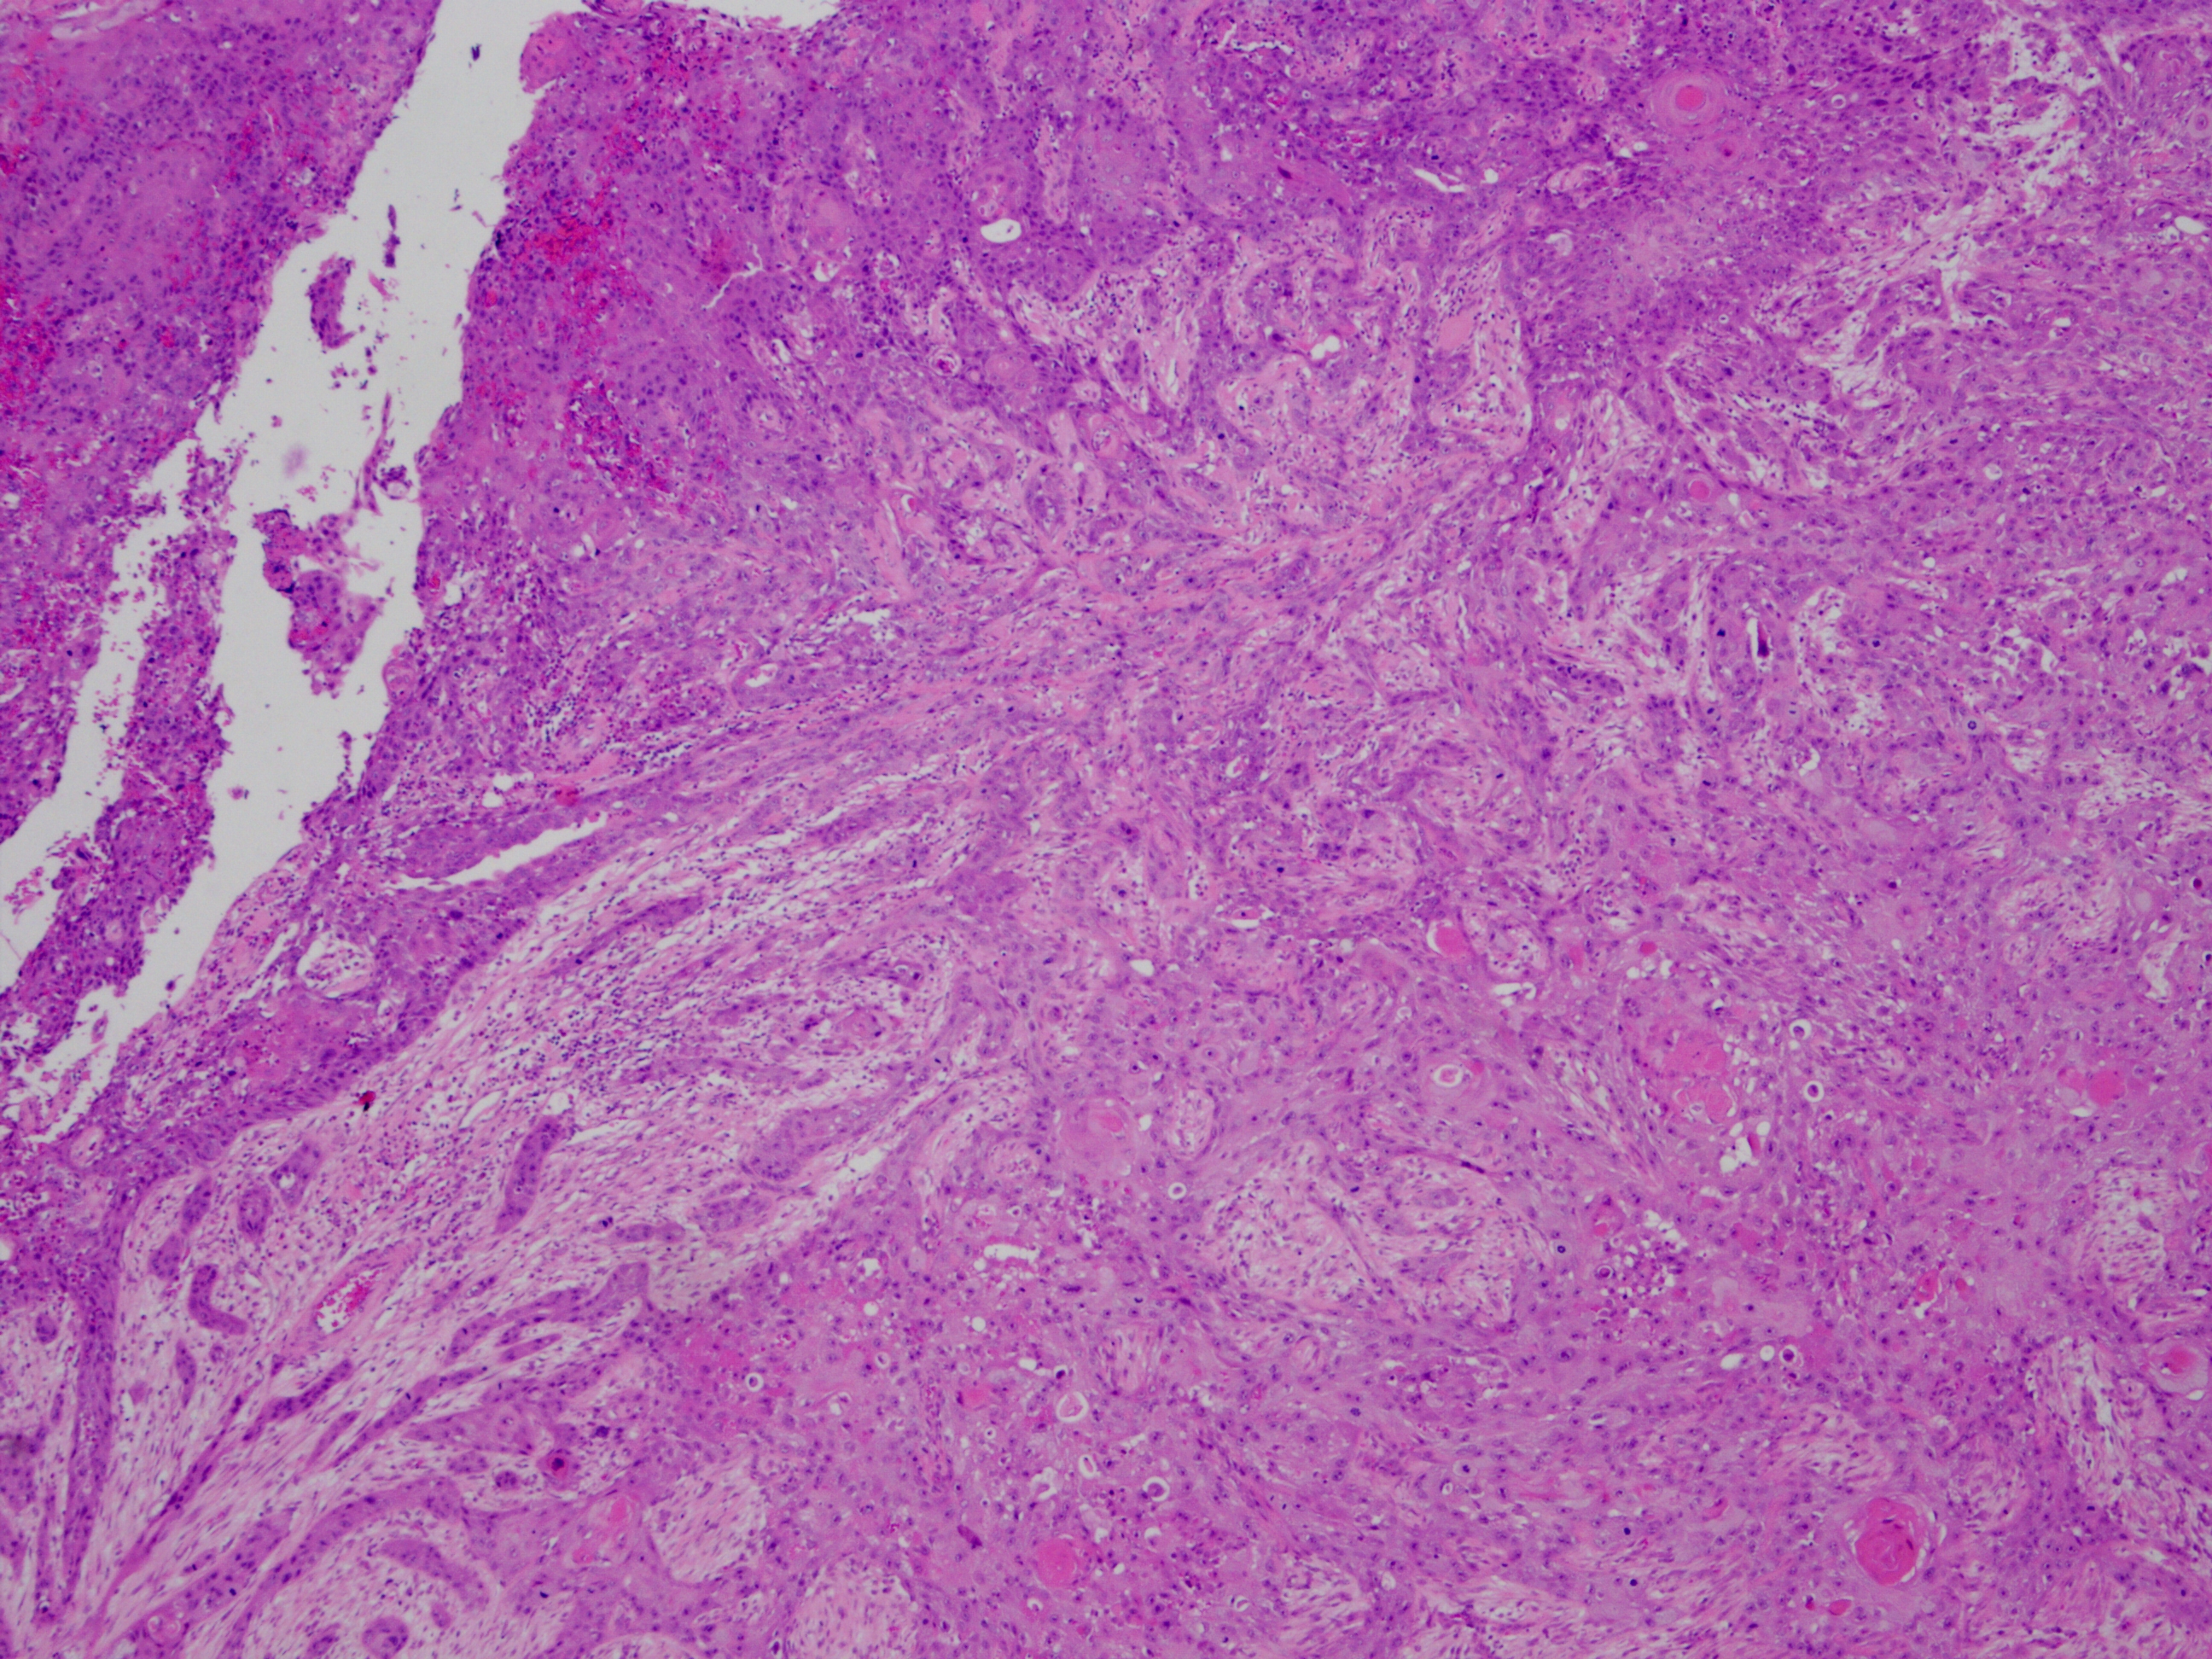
View 1: 4× objective.
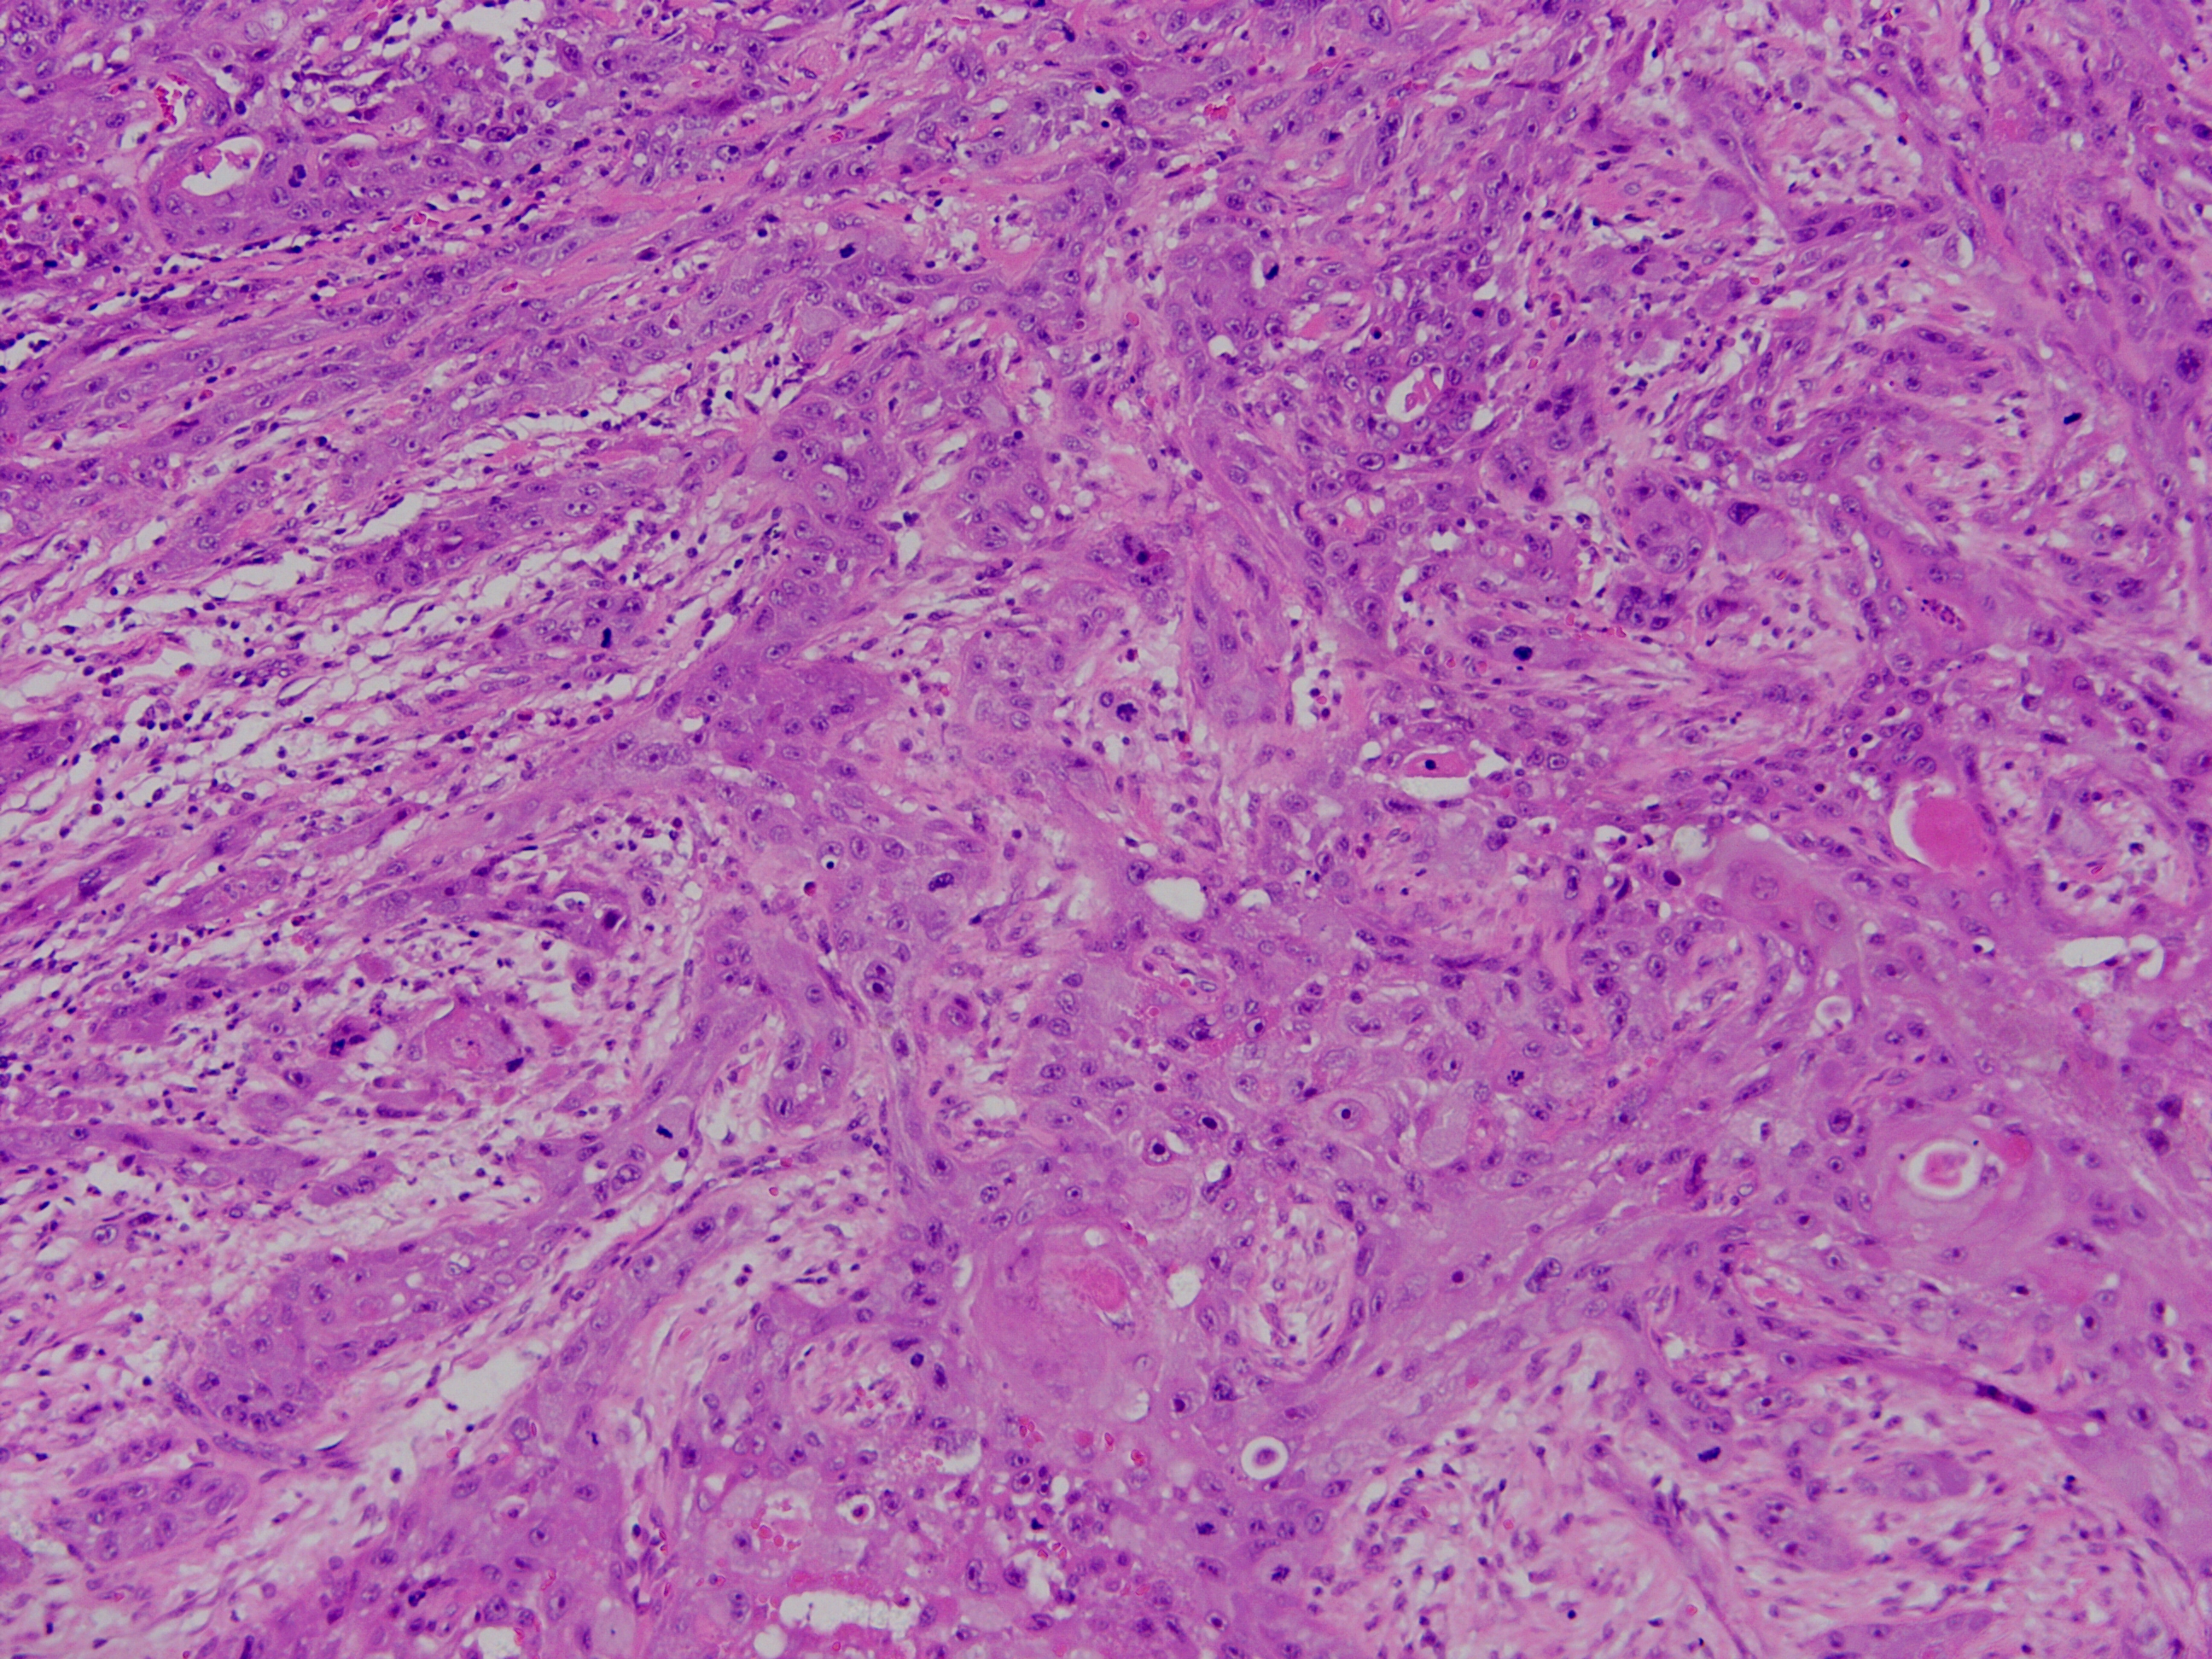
View 2: 10× objective.
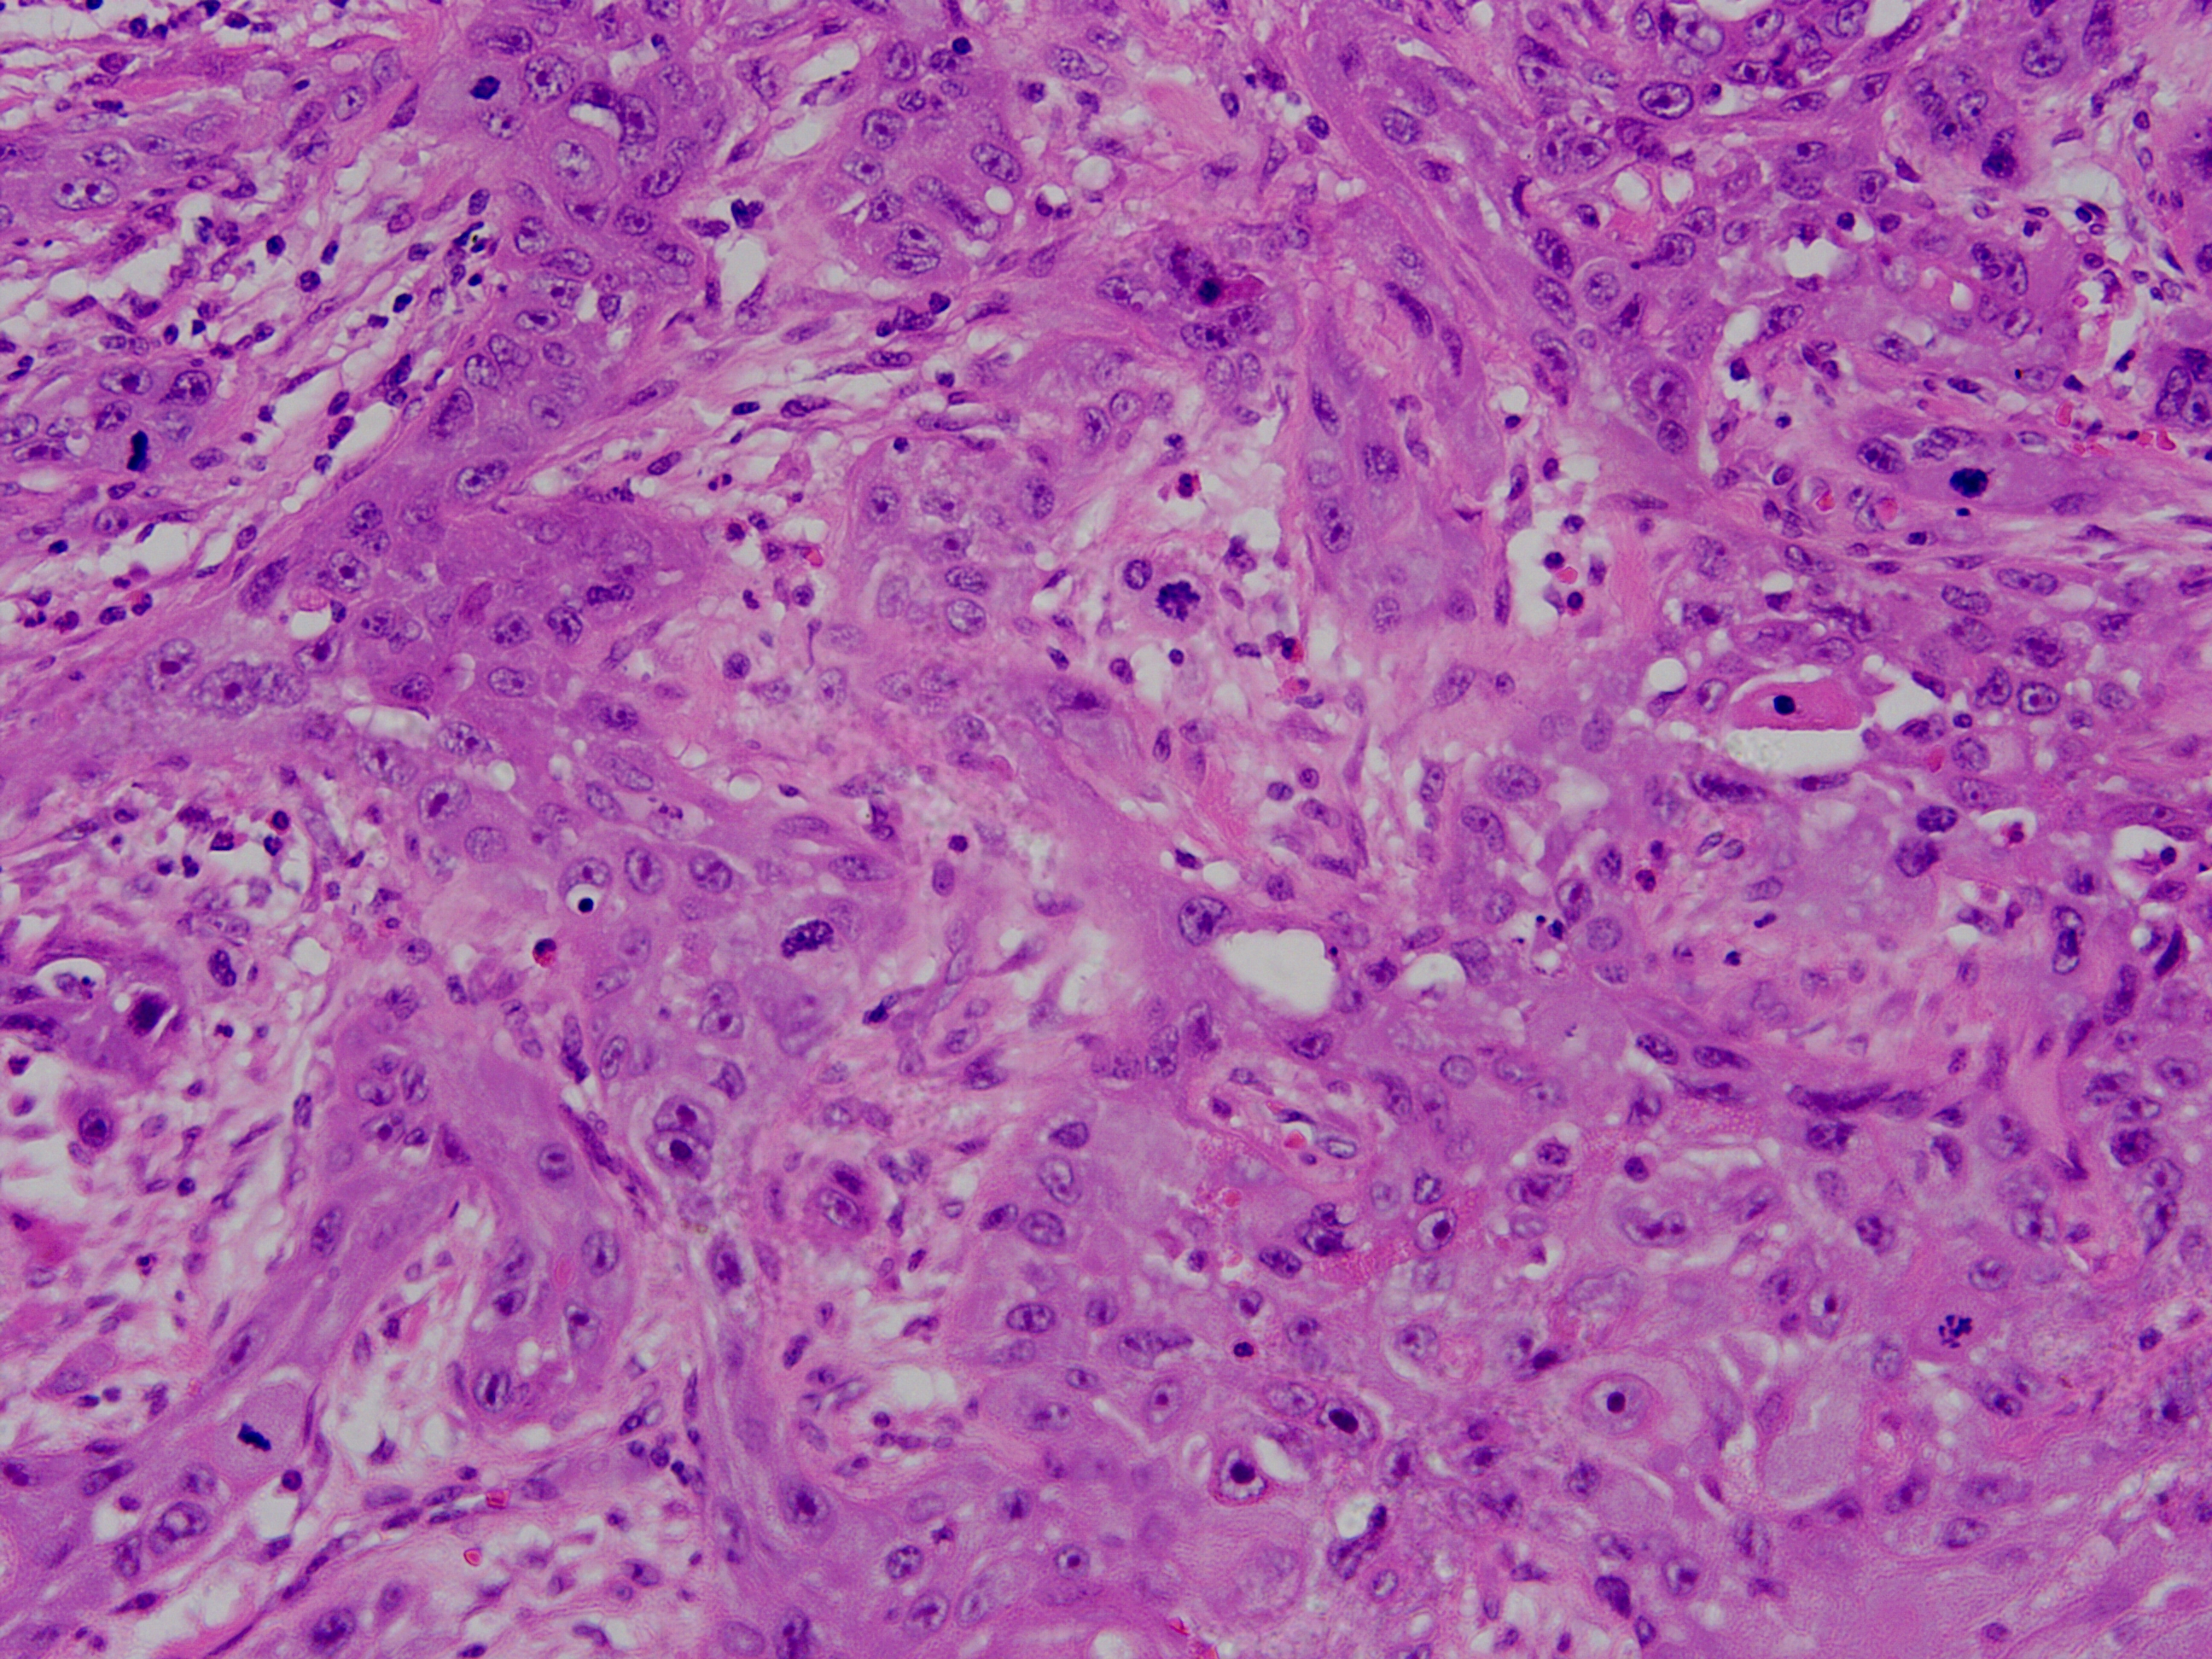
View 3: 20× objective.
Hematoxylin and eosin section from the gingiva or jaw, with the tumor photographed through the microscope.
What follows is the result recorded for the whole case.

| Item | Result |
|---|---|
| Diagnosis | oral squamous cell carcinoma |
| Histologic grade | poorly differentiated |